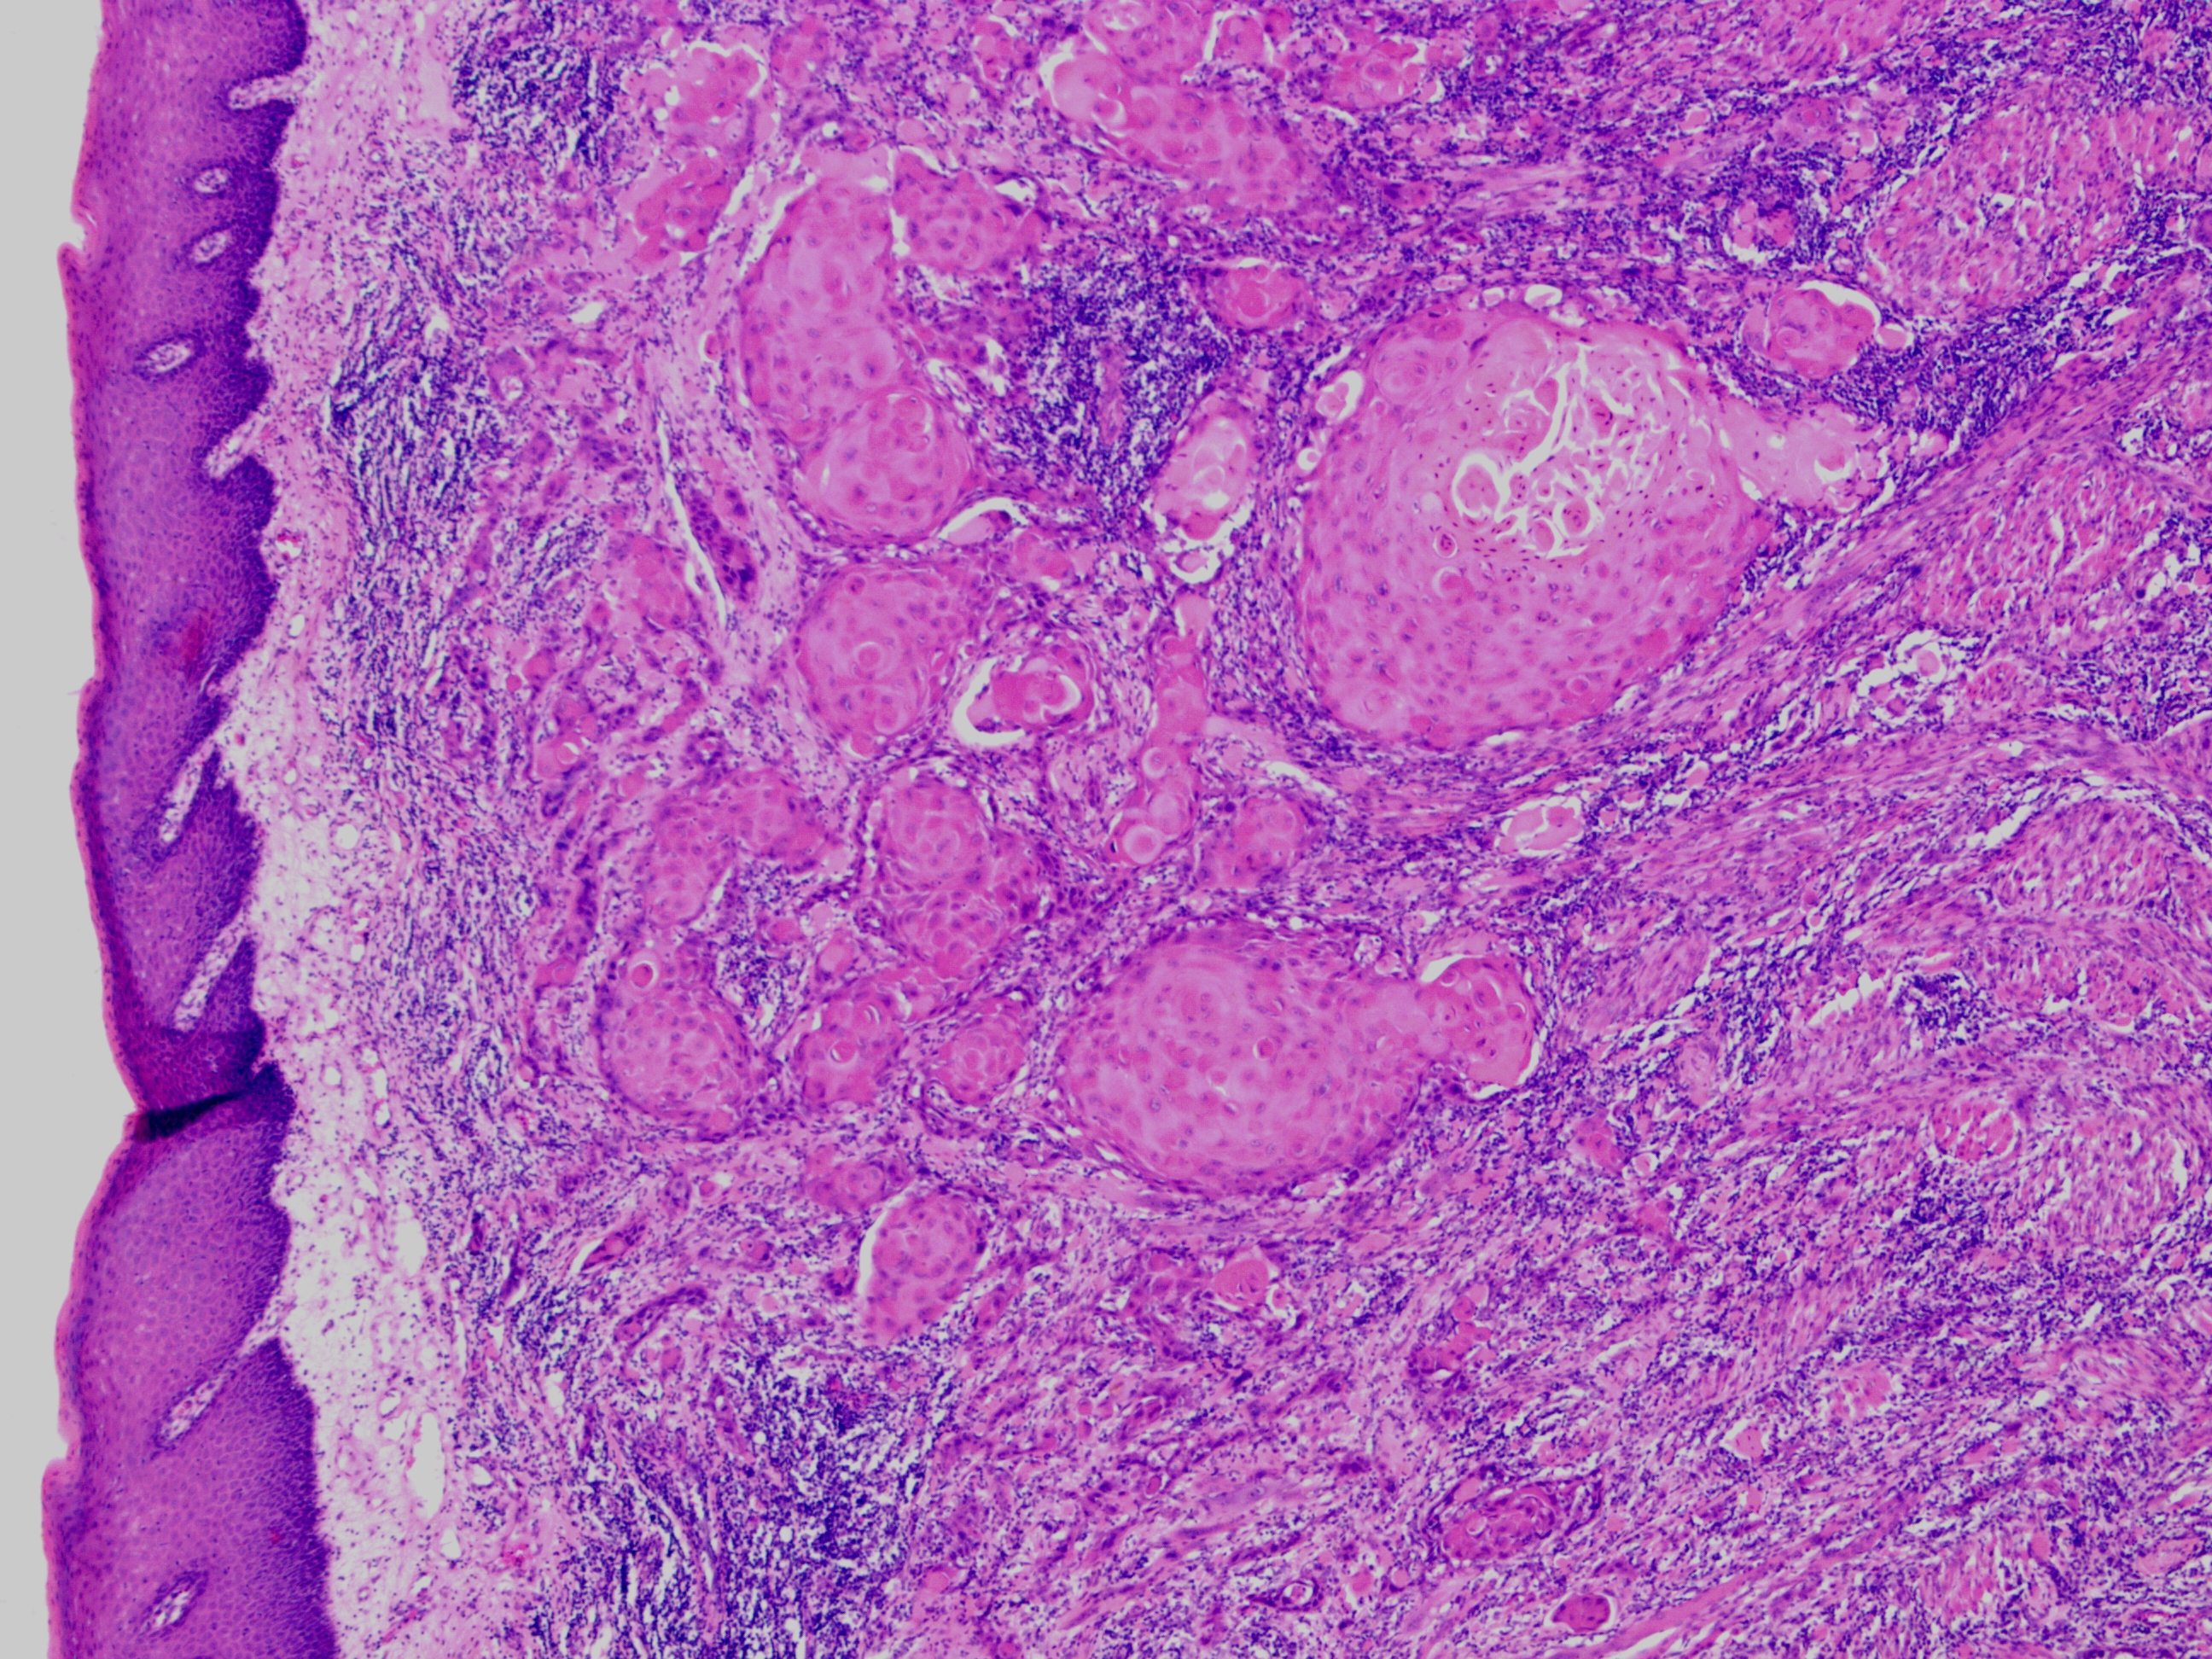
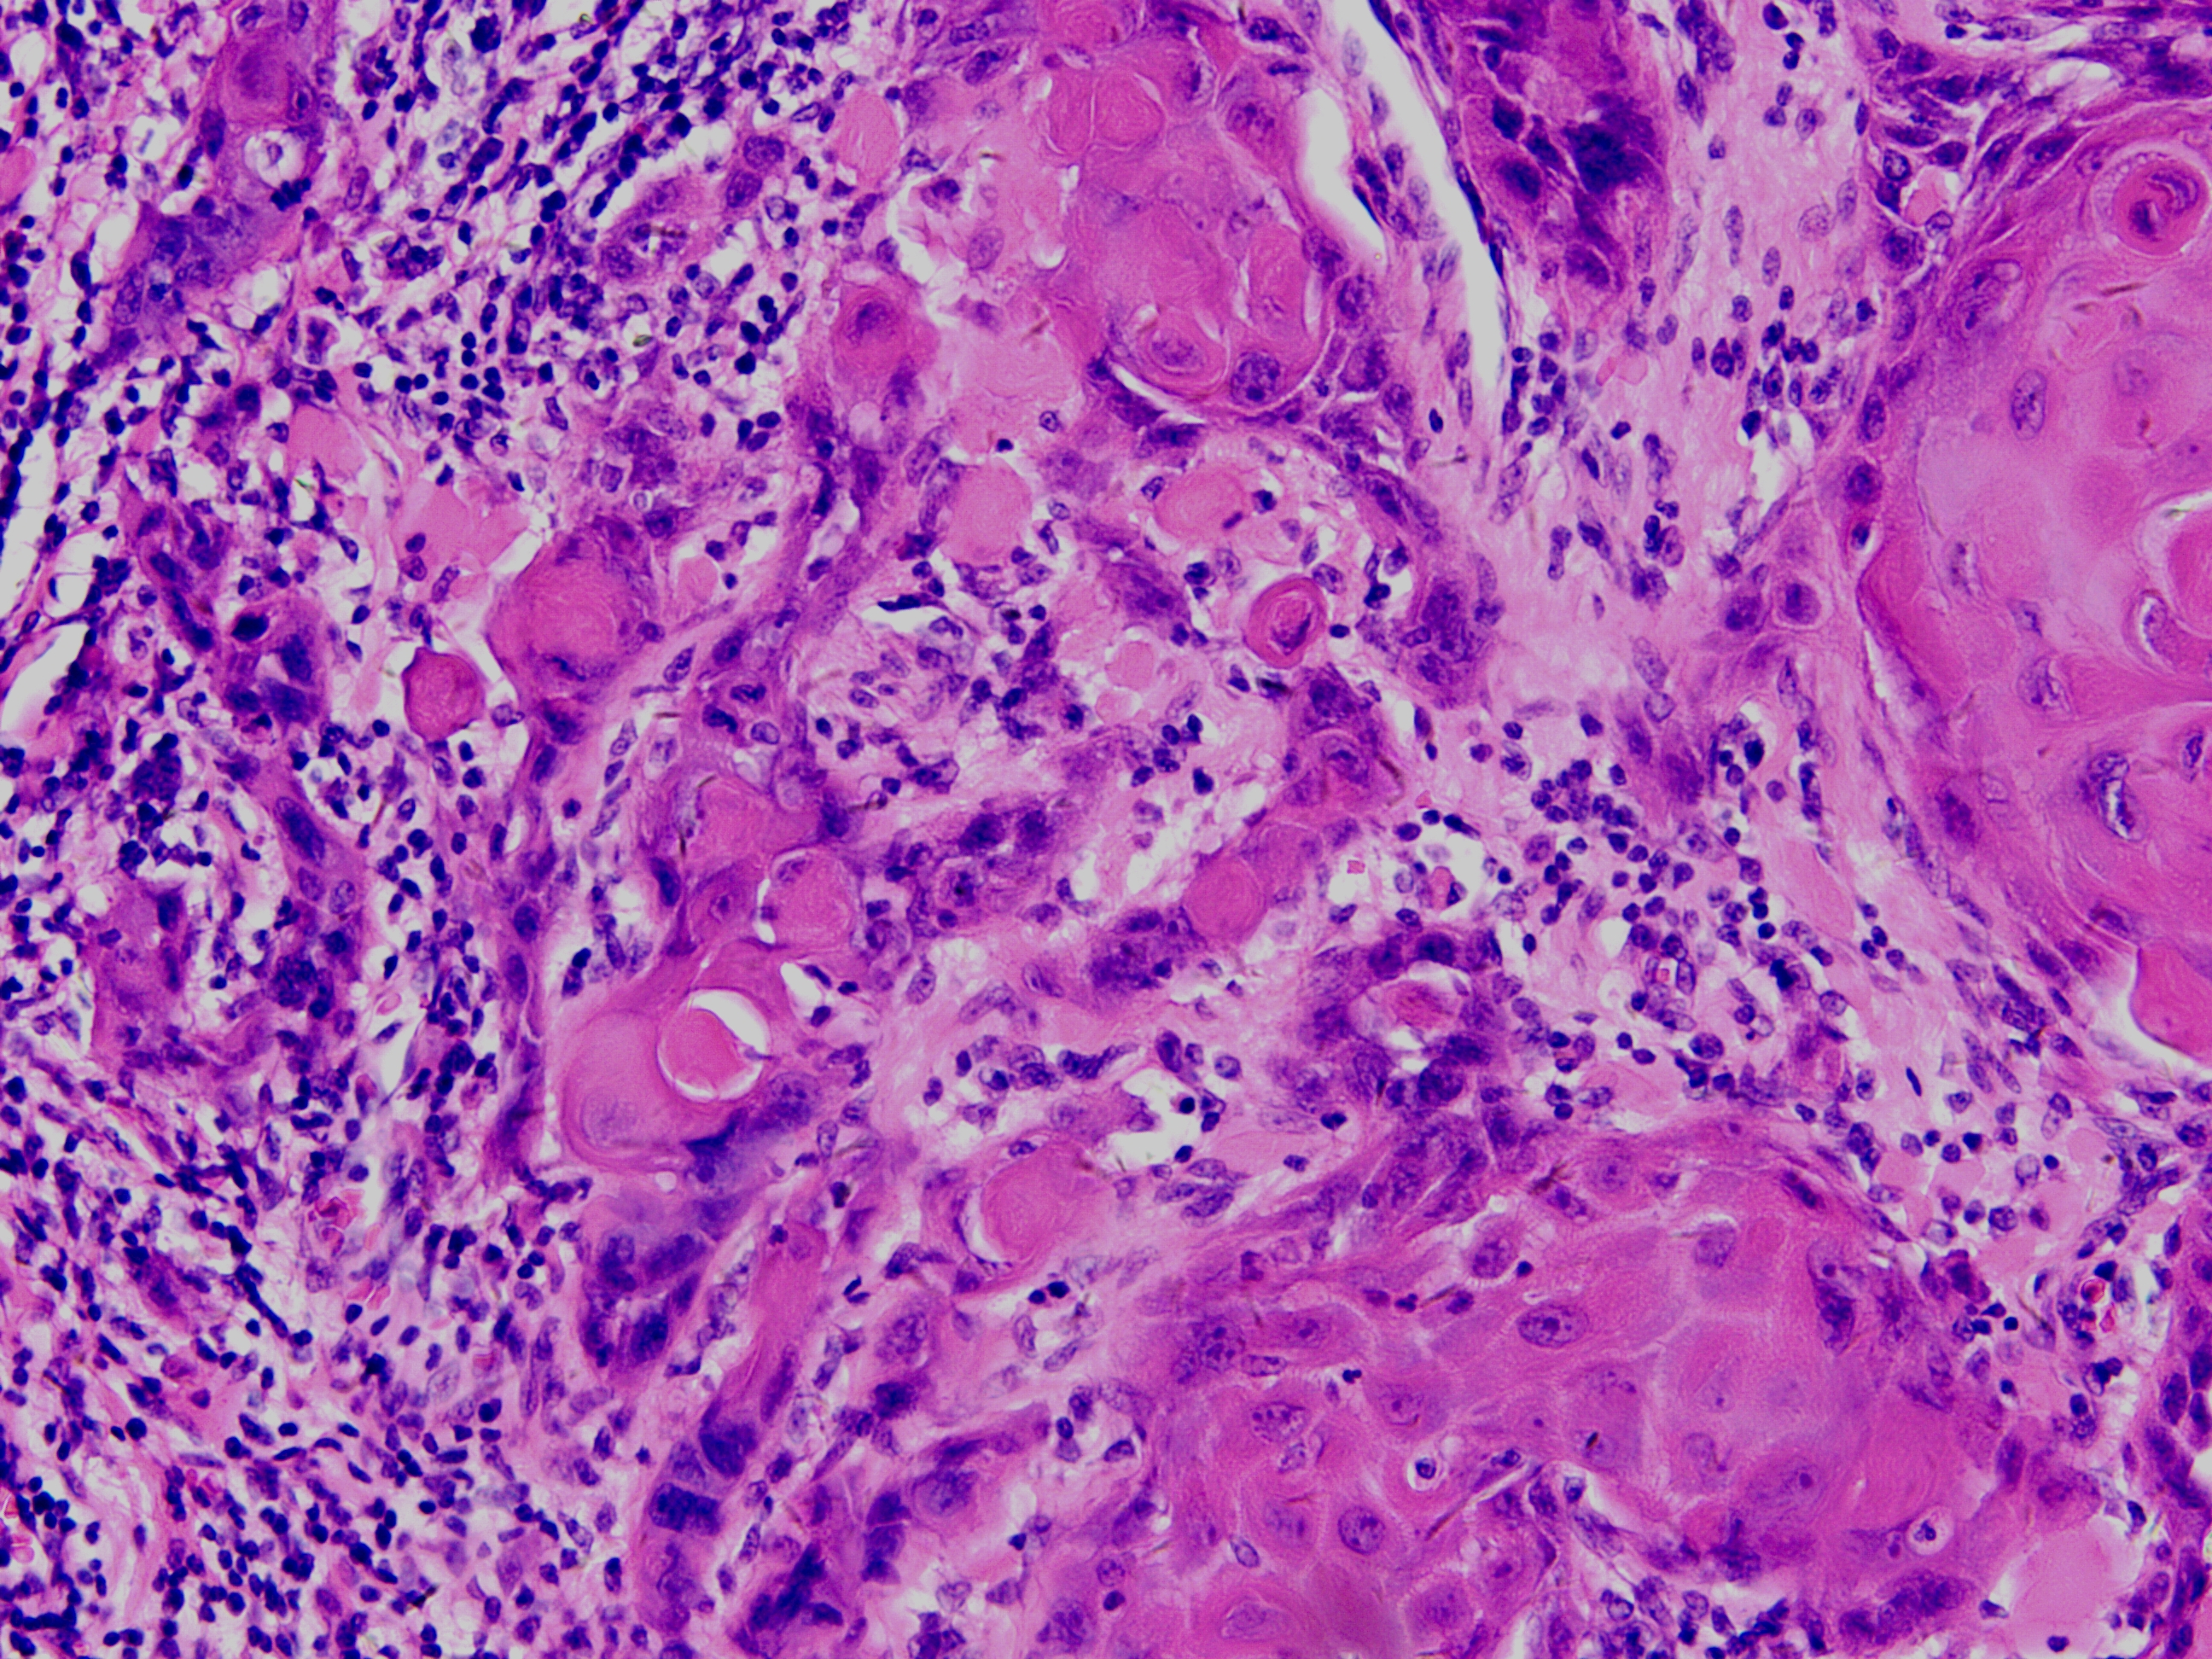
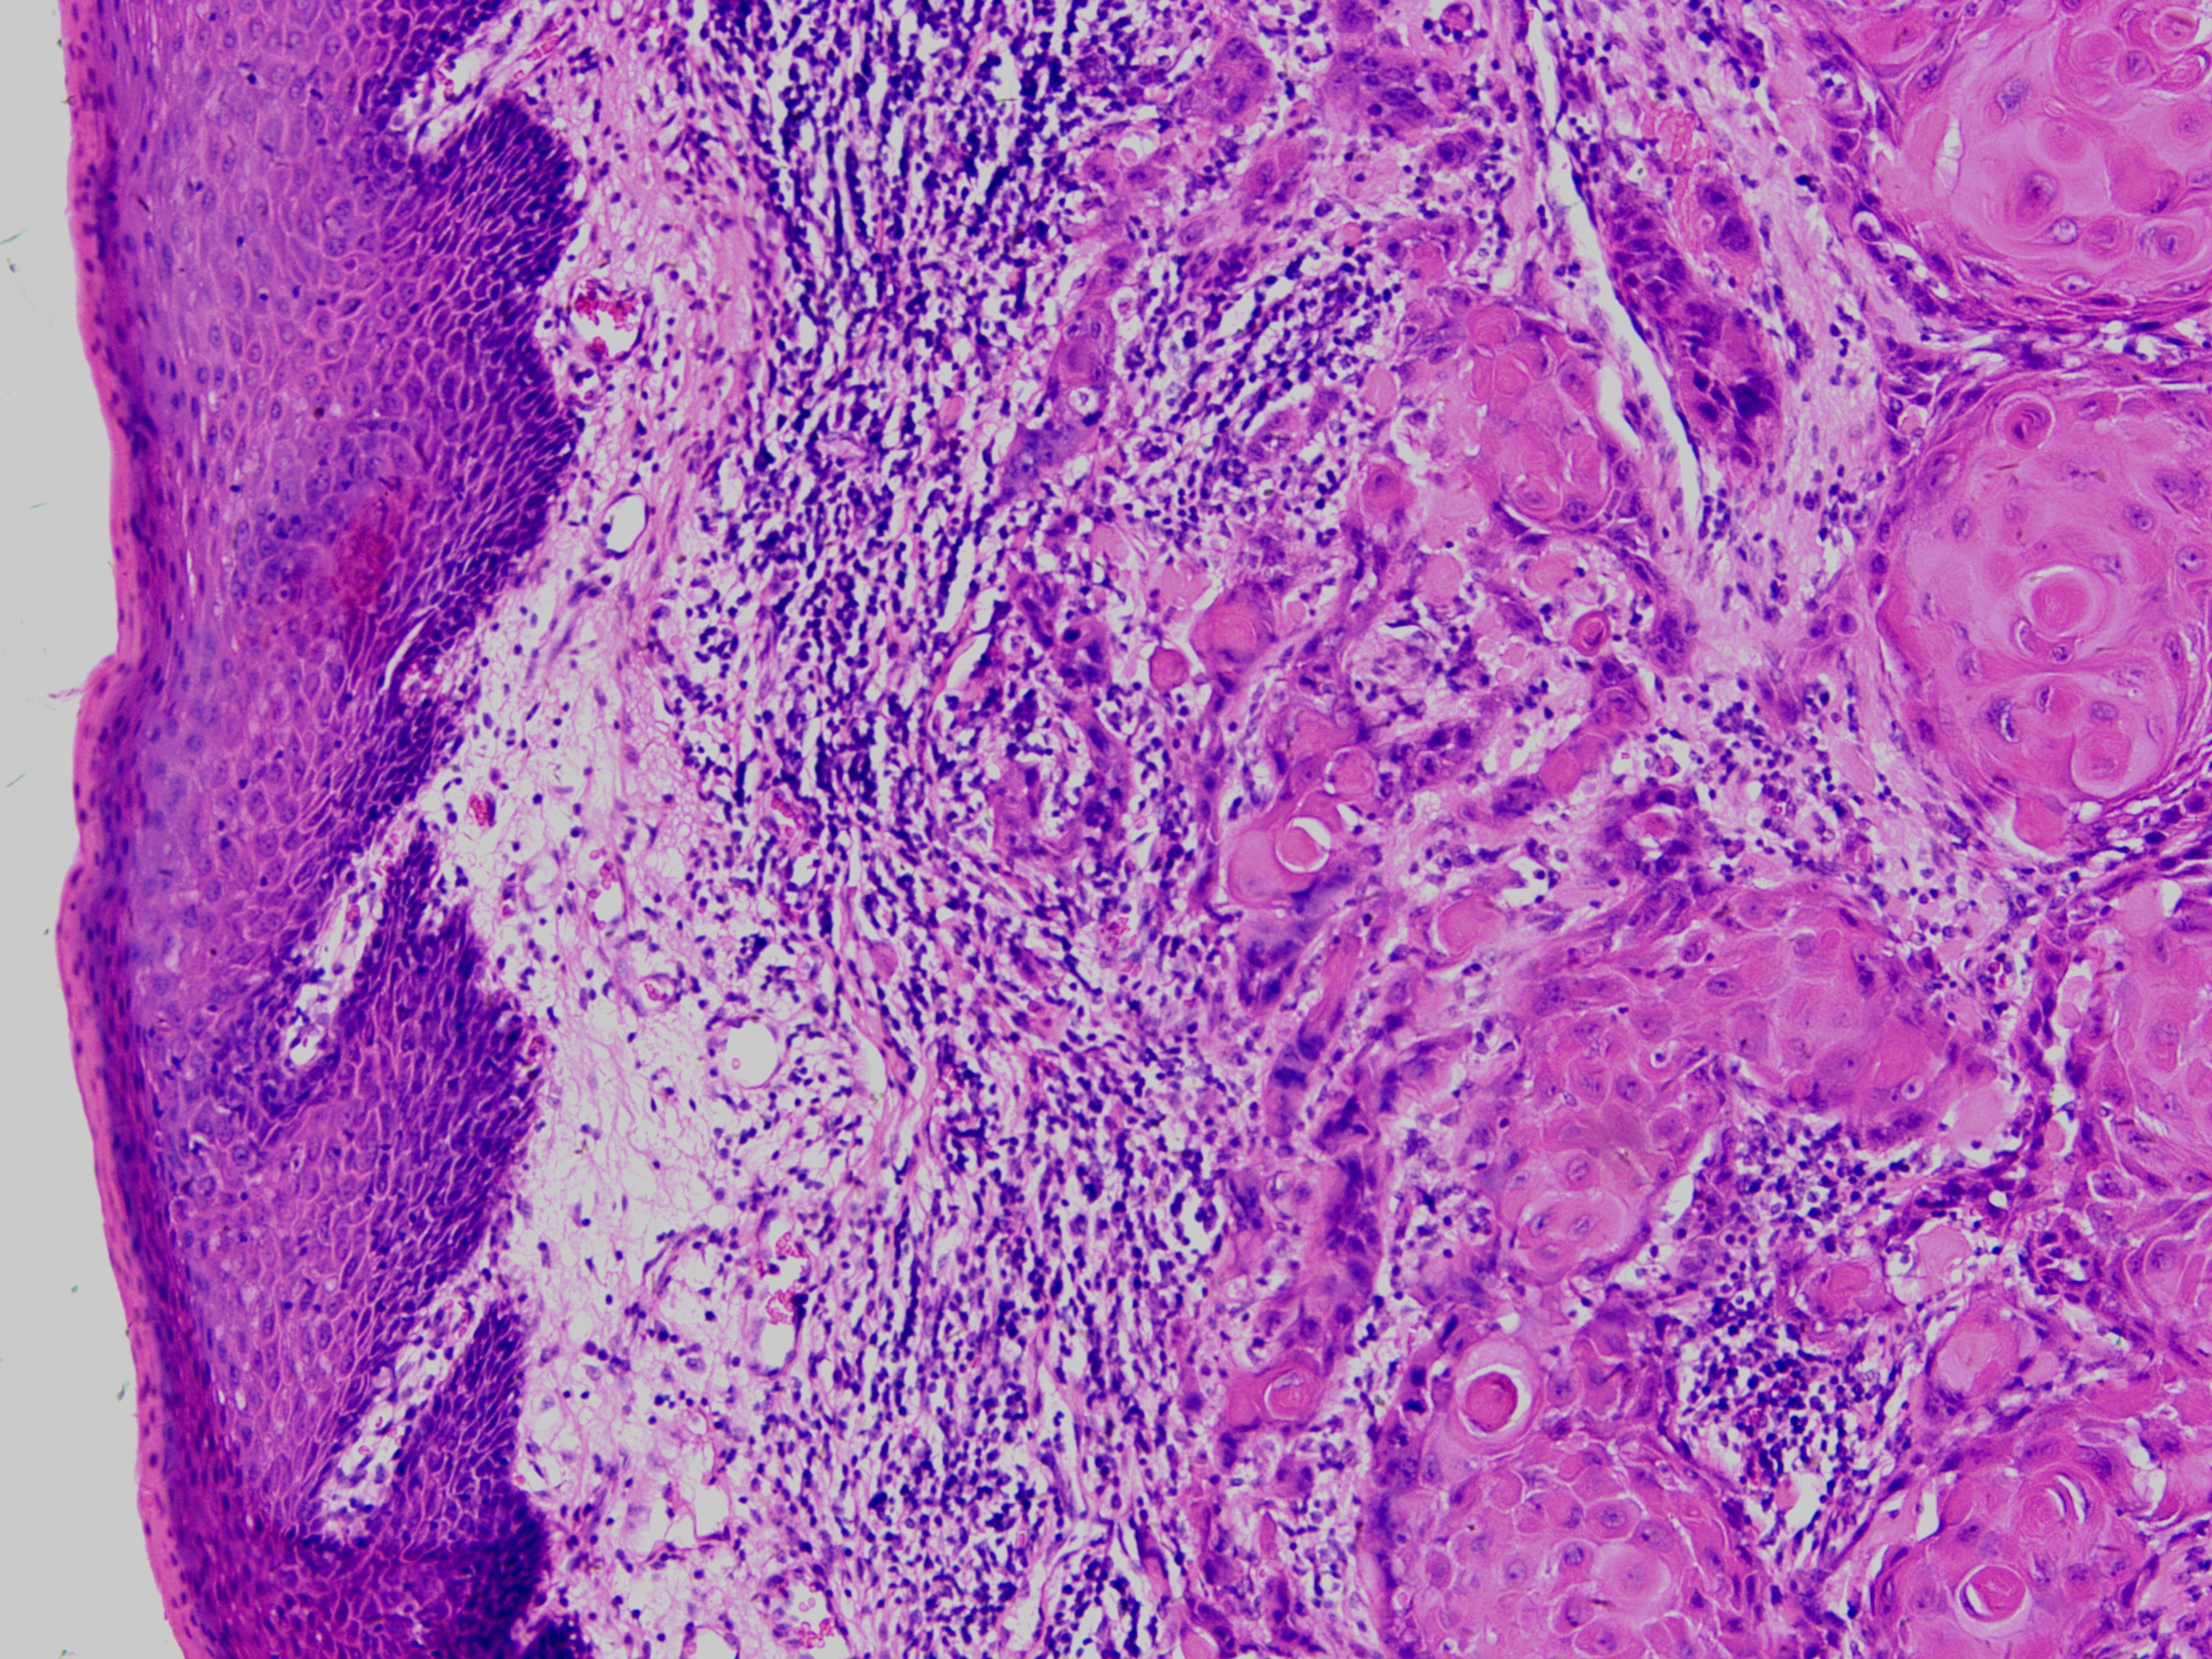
Light microscopy, hematoxylin and eosin stain, tissue from the tongue. In view is the lesion at ×40, ×200 and ×100, in that order.
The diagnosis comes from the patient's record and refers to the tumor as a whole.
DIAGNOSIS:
Oral squamous cell carcinoma.